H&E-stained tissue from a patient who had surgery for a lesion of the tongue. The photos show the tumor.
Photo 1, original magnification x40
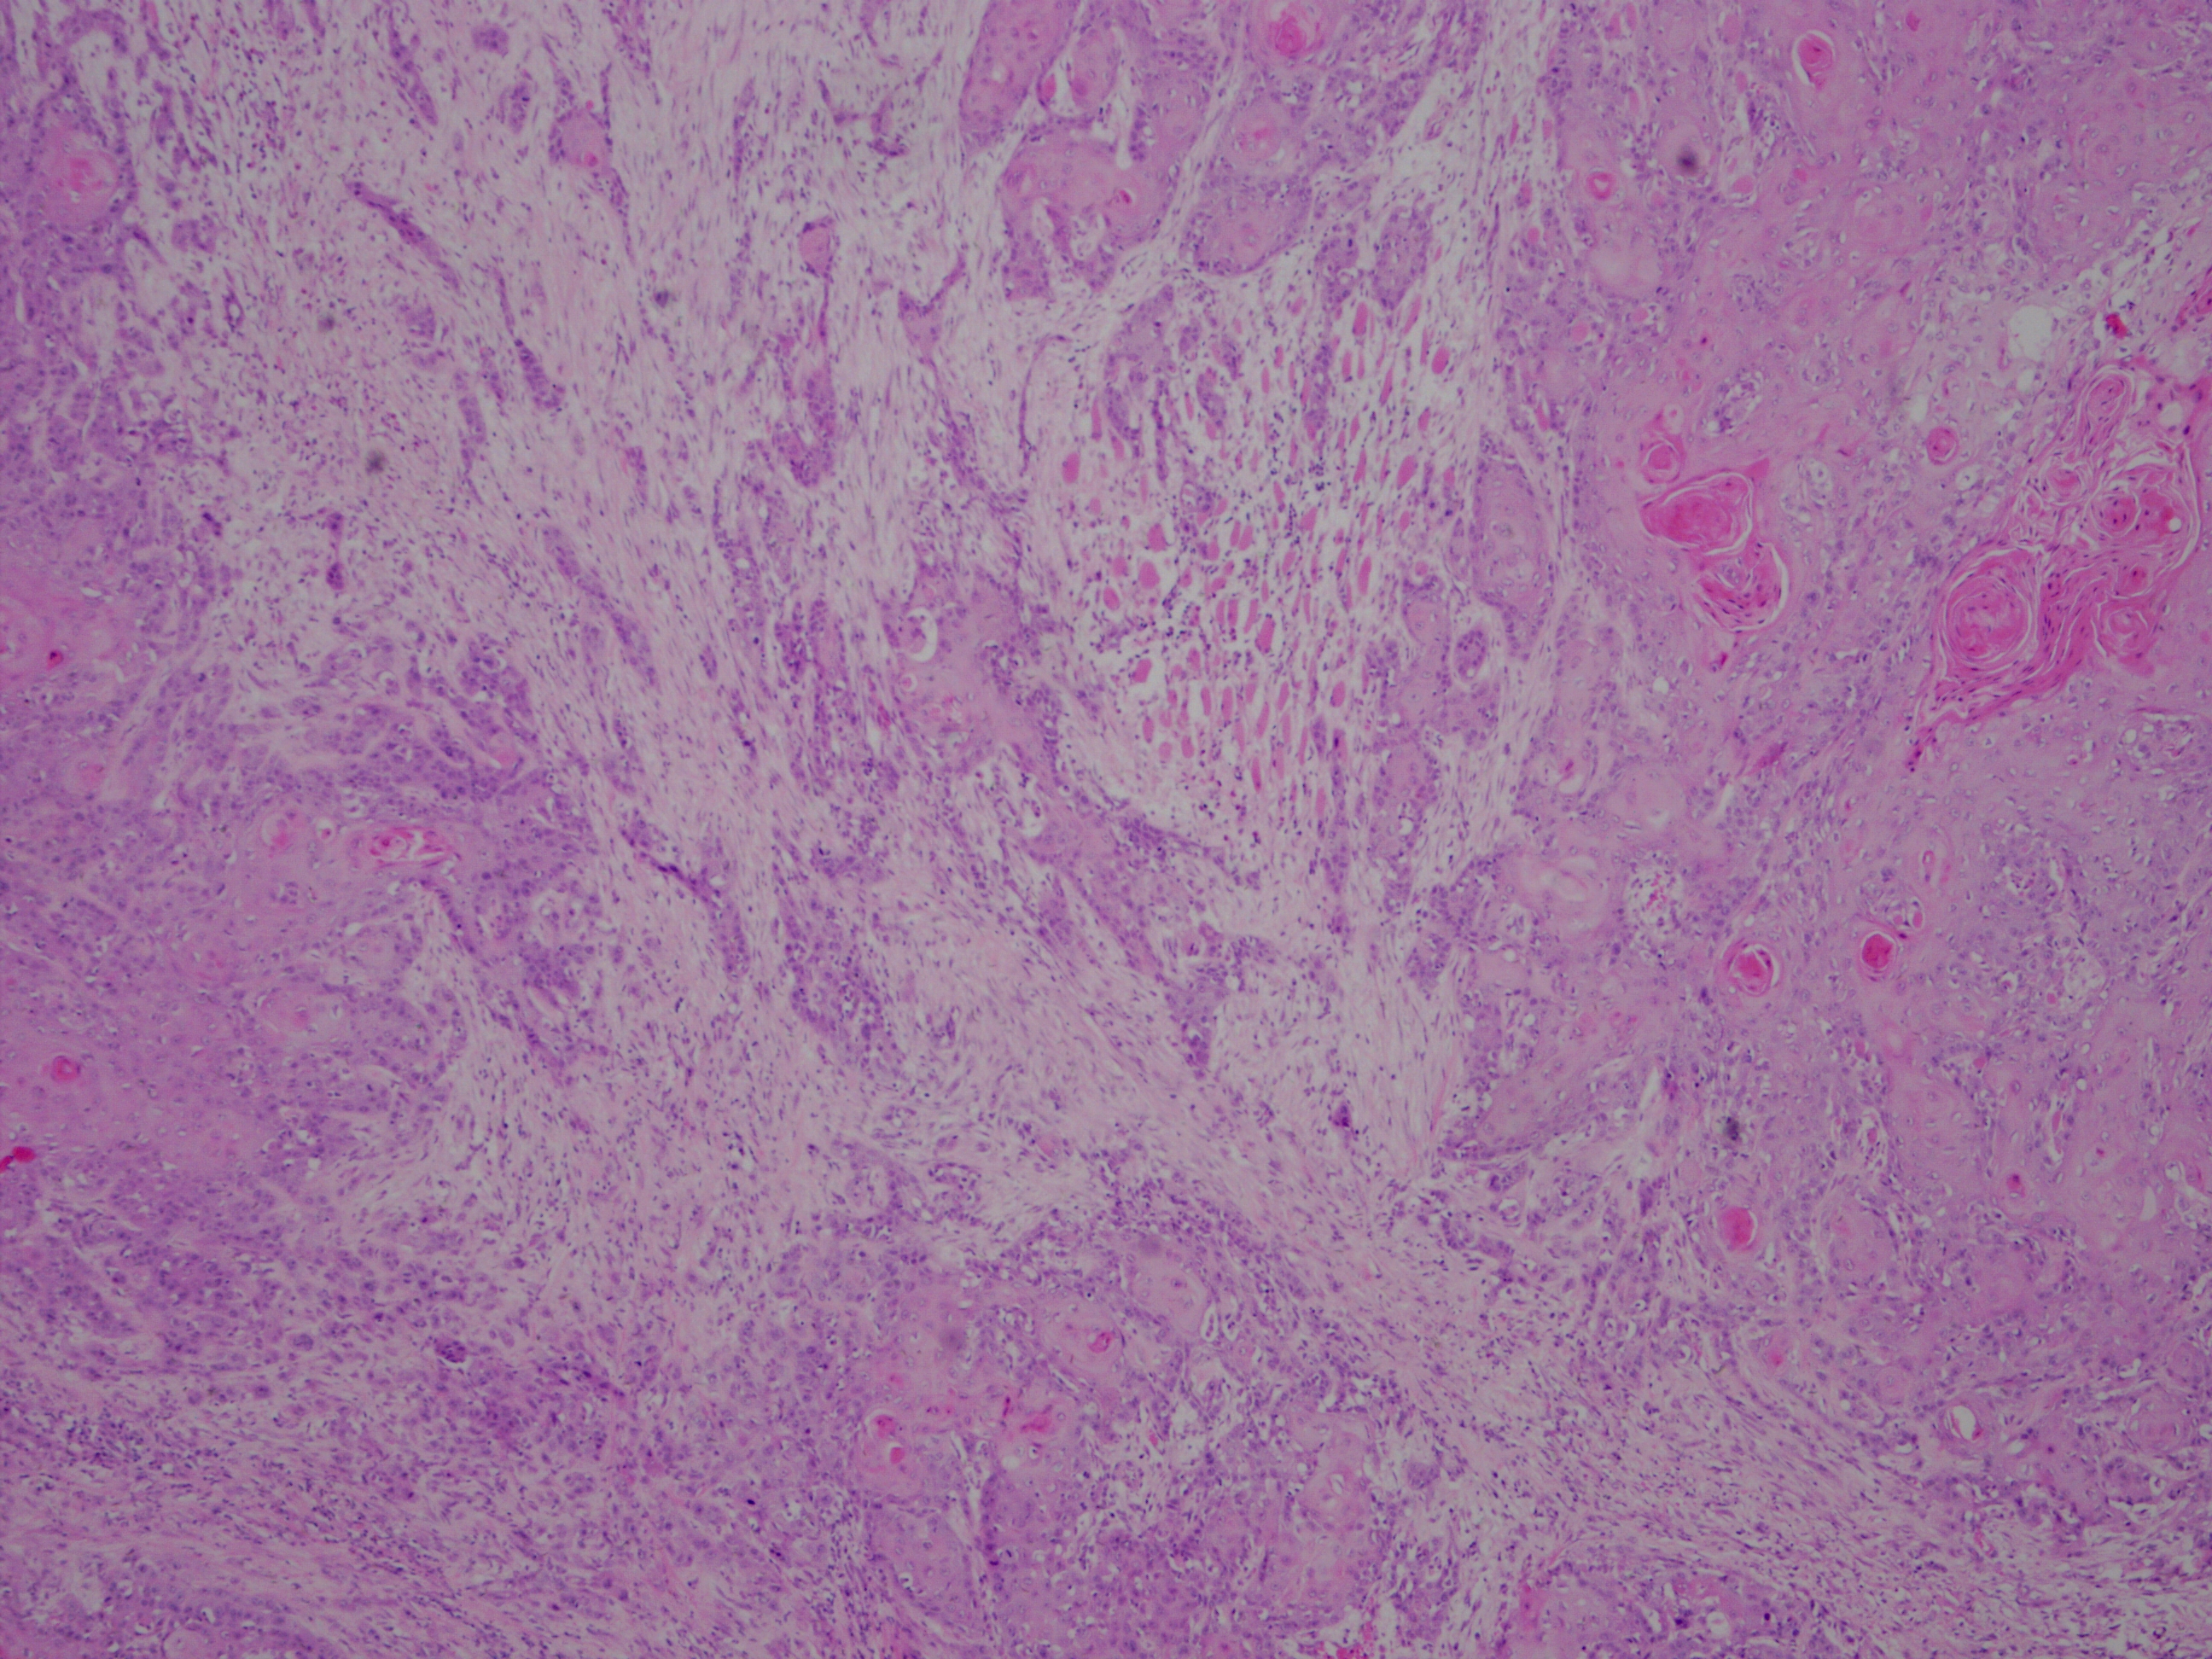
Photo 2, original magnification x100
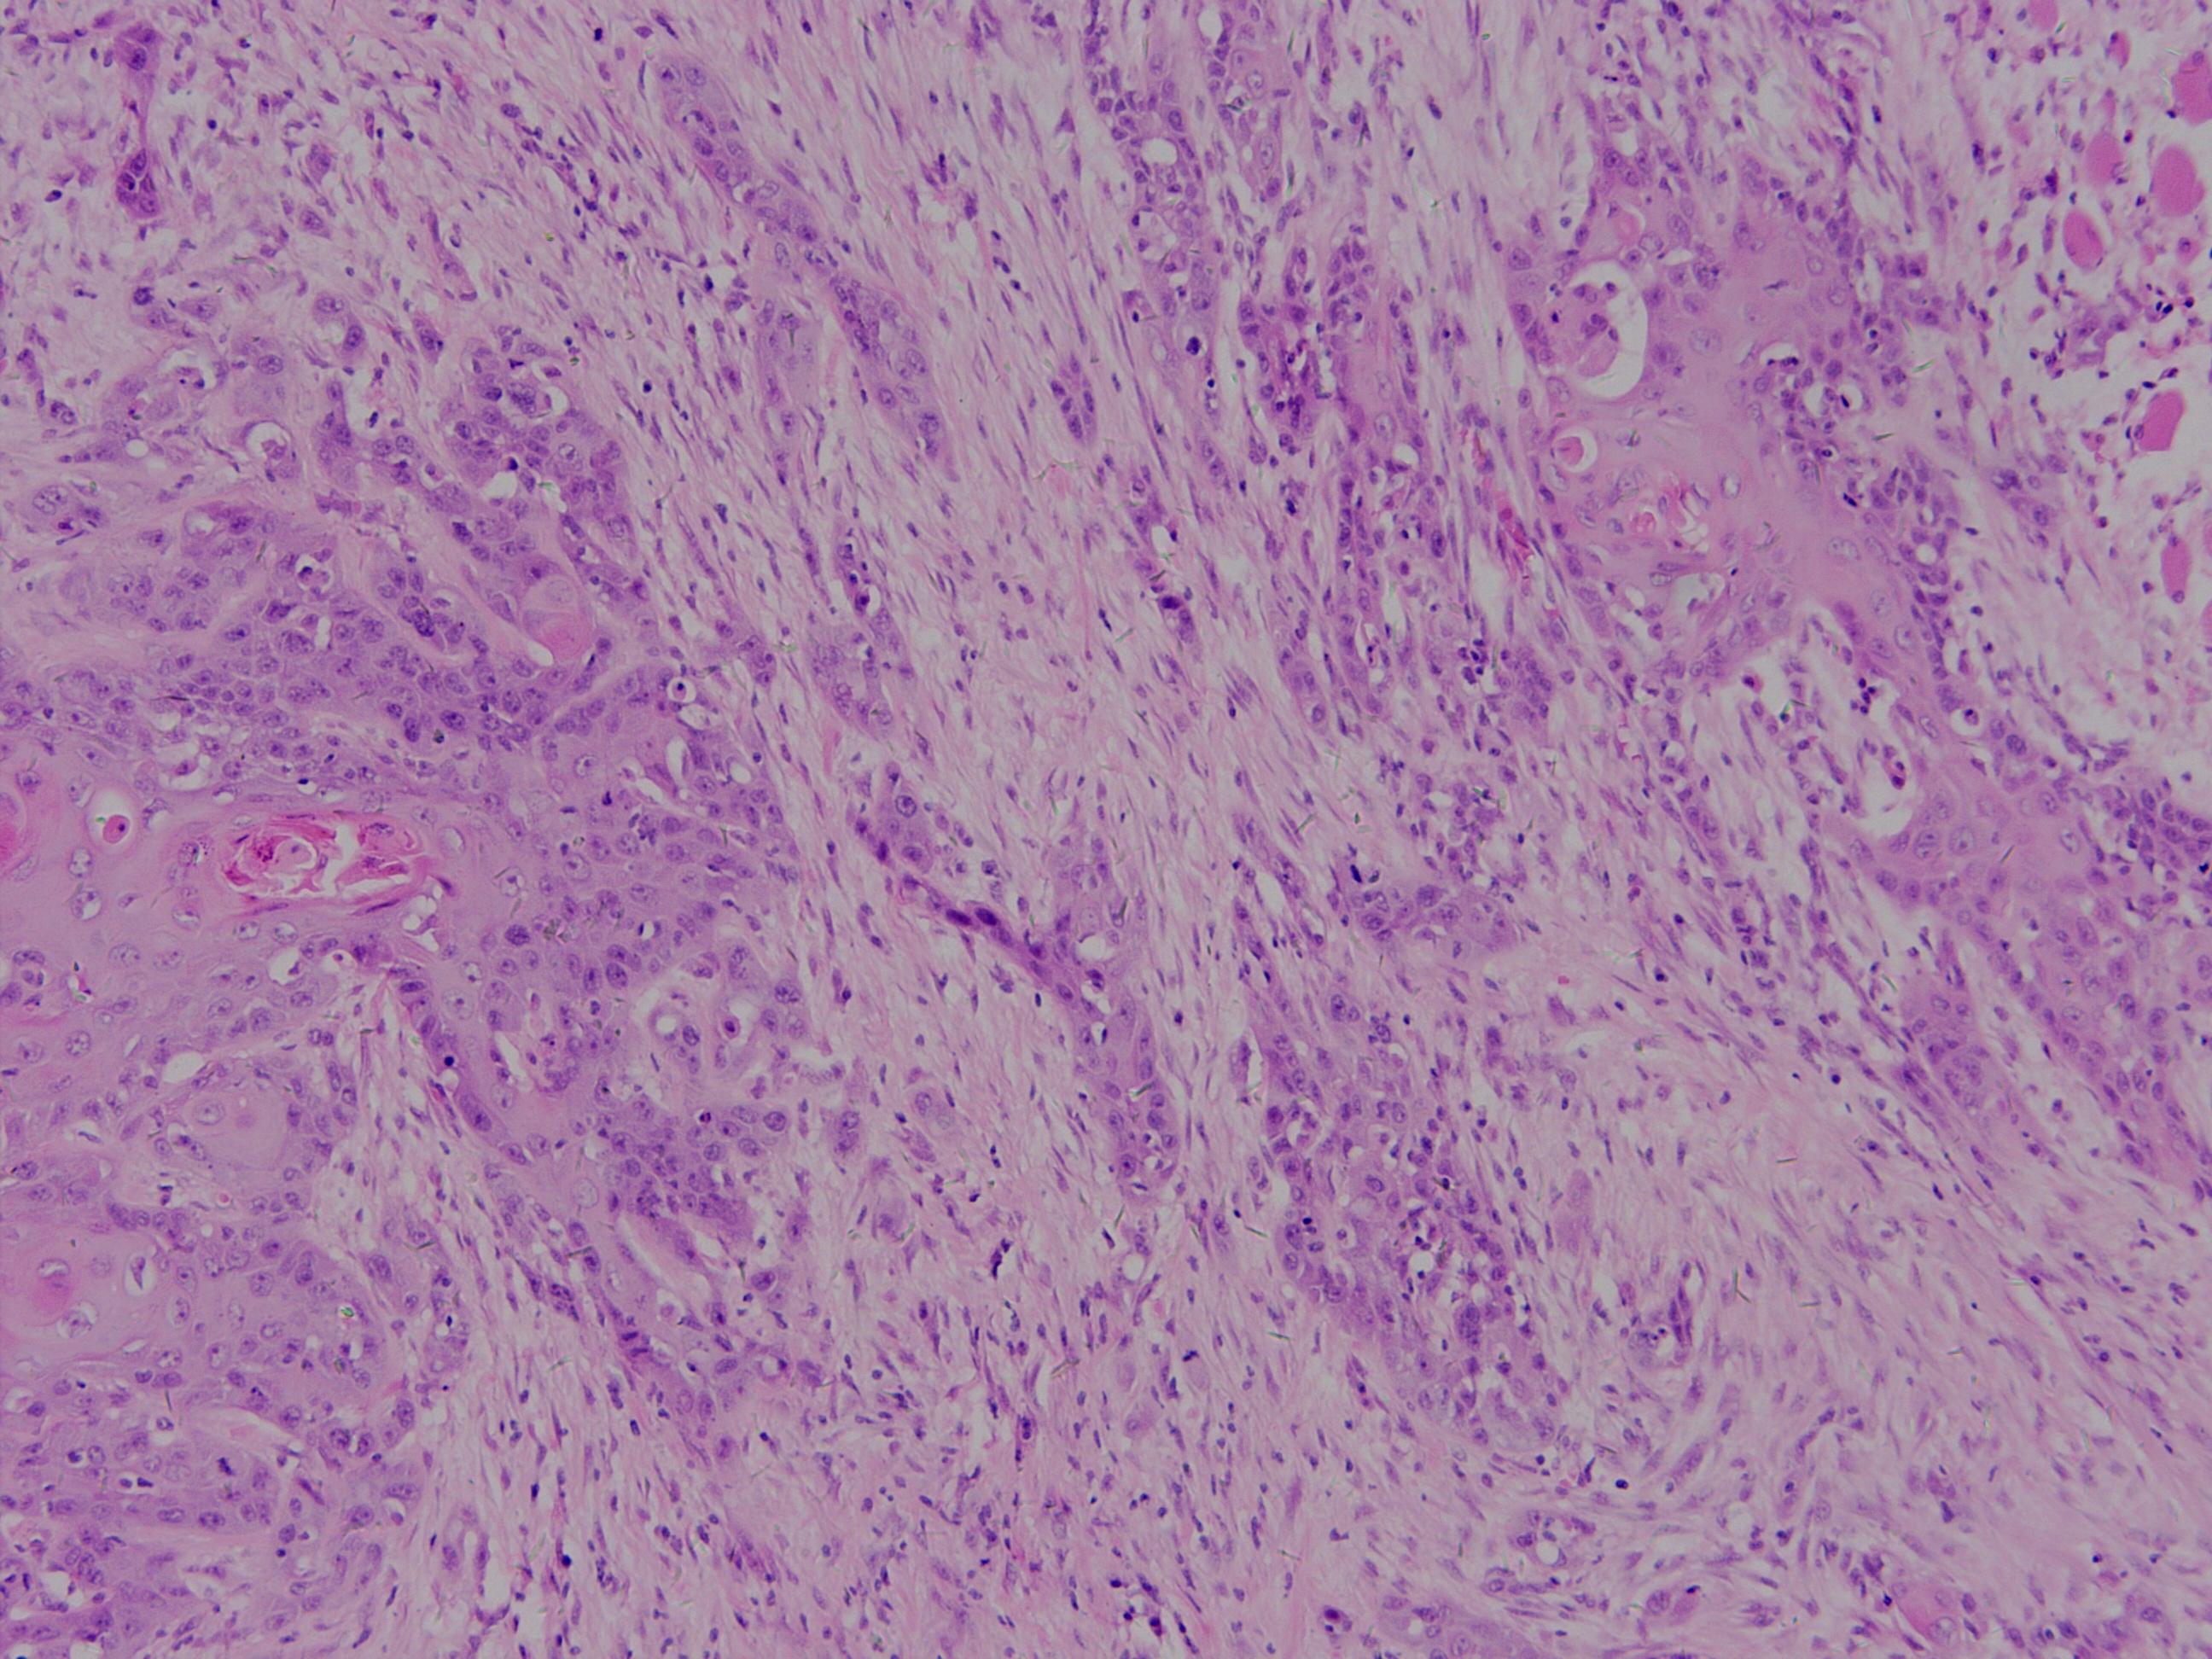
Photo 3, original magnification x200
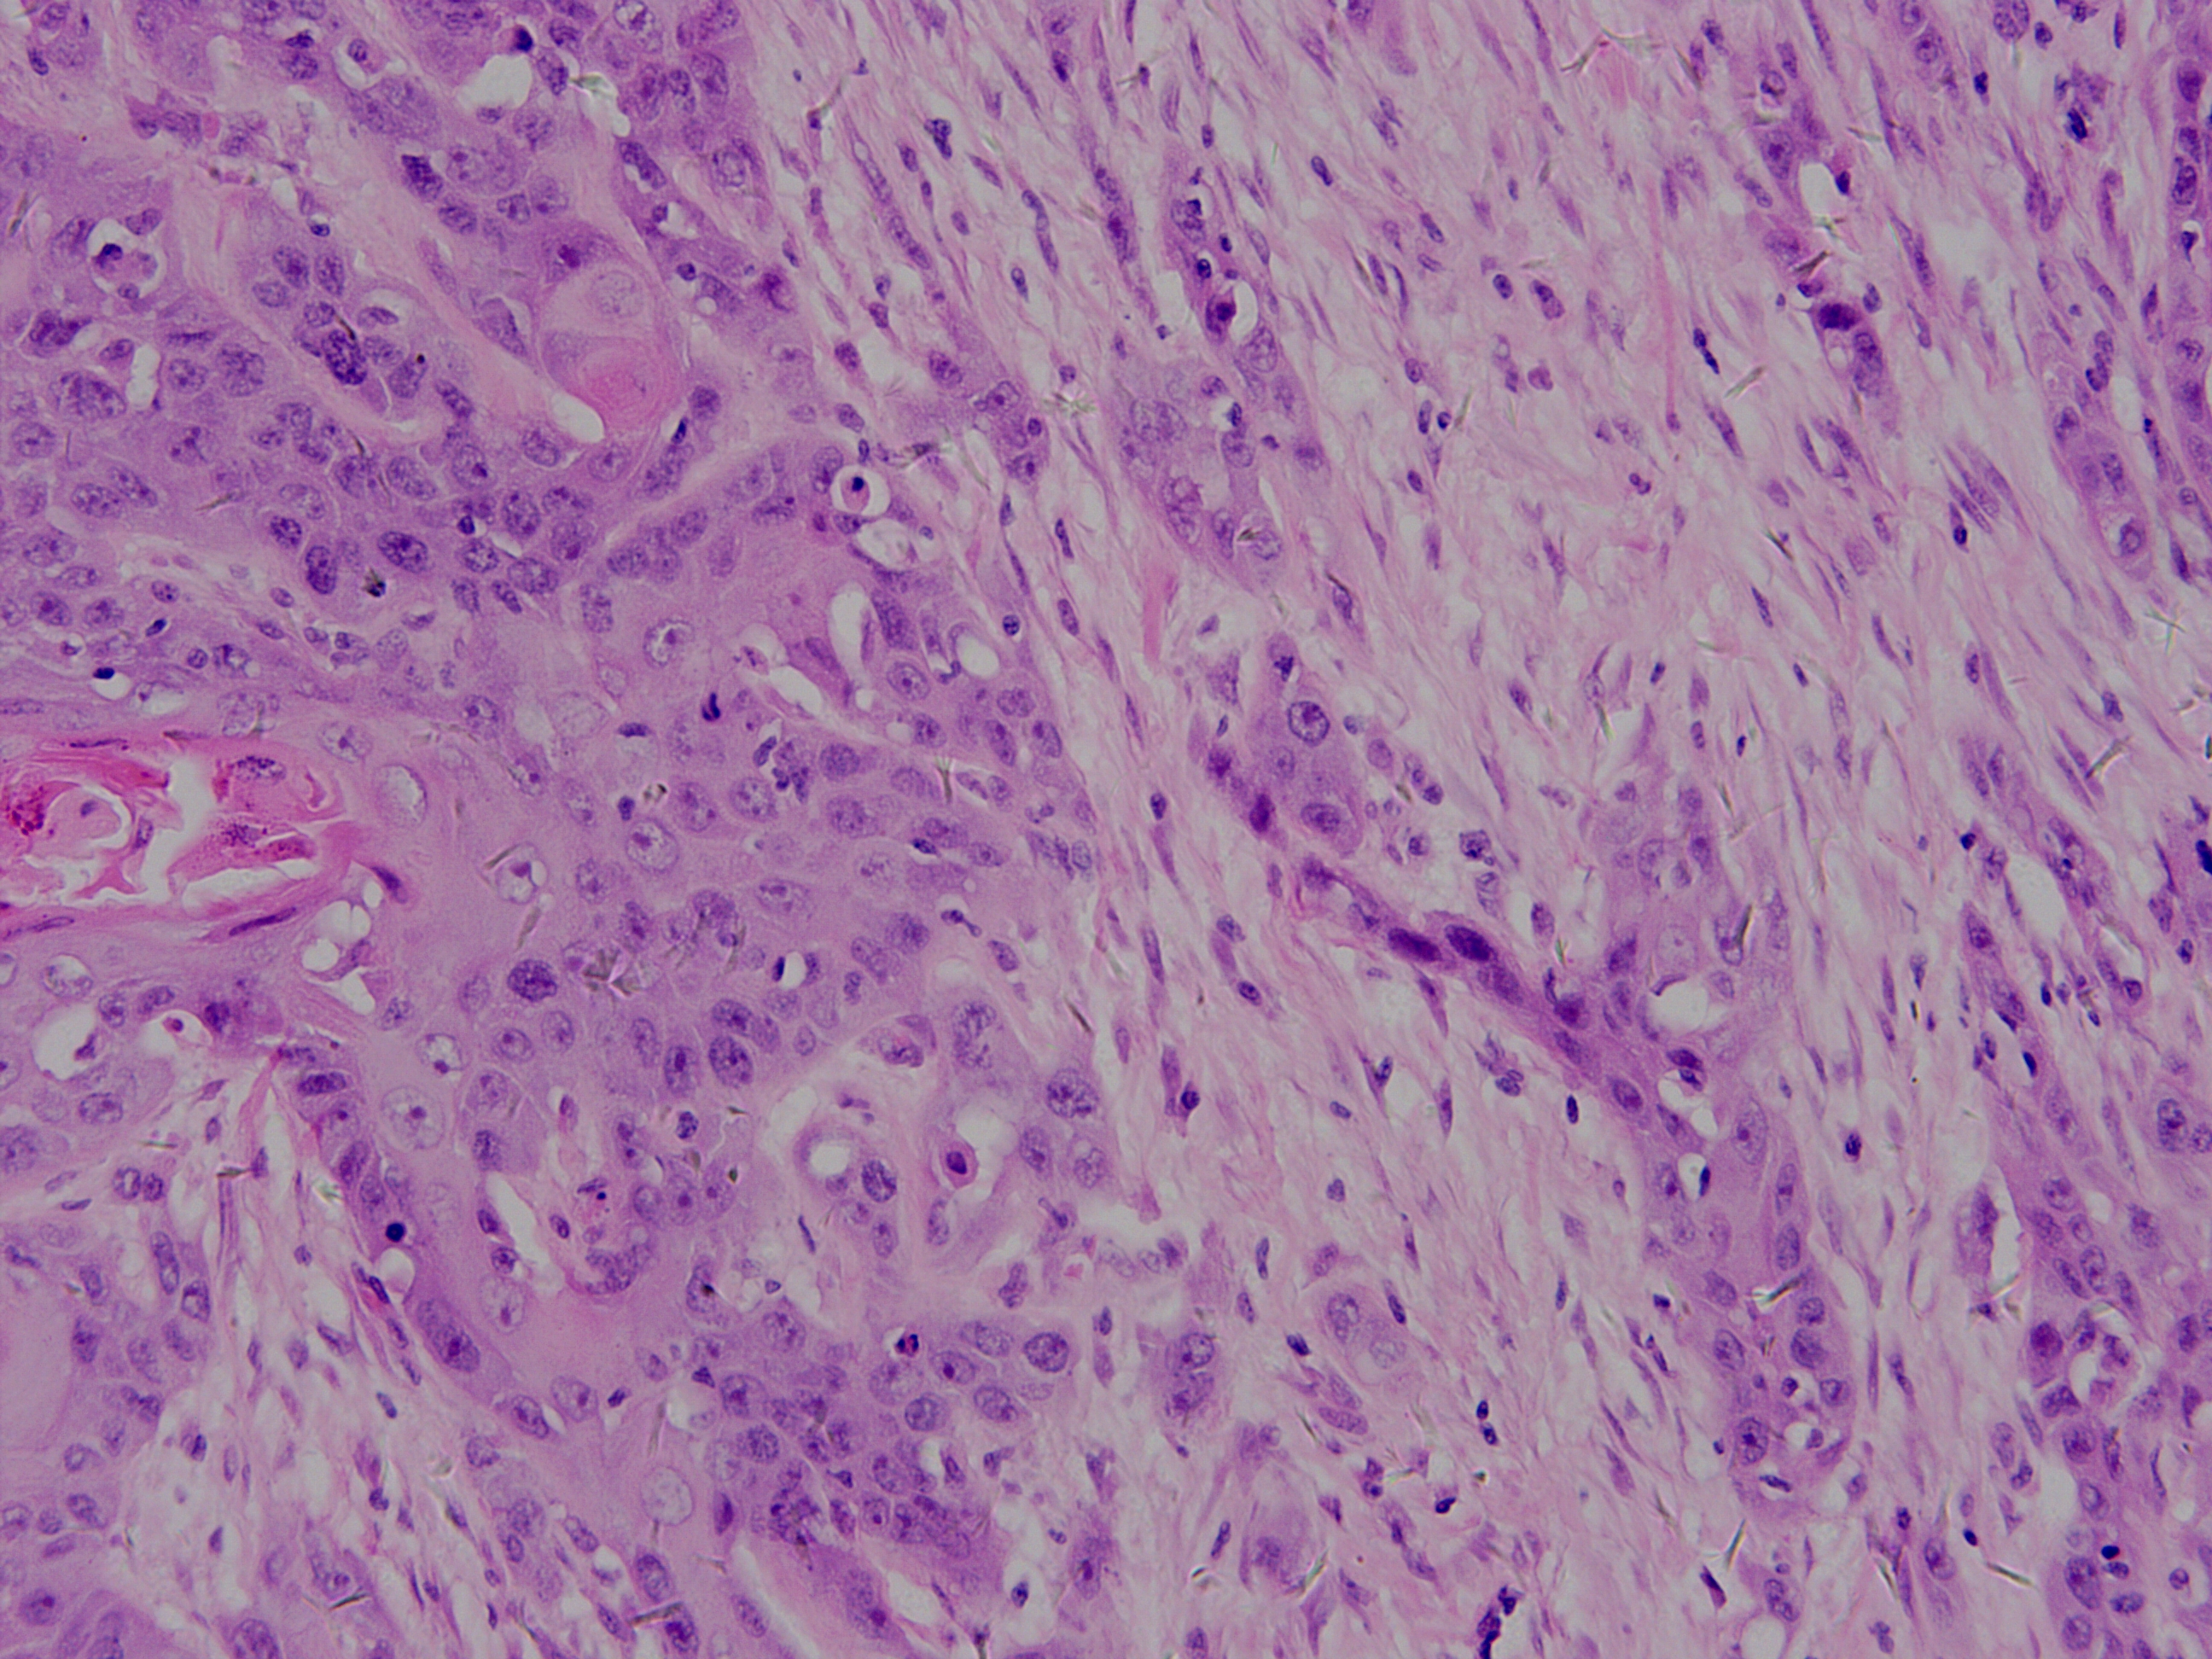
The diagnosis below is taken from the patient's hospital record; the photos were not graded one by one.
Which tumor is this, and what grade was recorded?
Squamous cell carcinoma (SCC), poorly differentiated.